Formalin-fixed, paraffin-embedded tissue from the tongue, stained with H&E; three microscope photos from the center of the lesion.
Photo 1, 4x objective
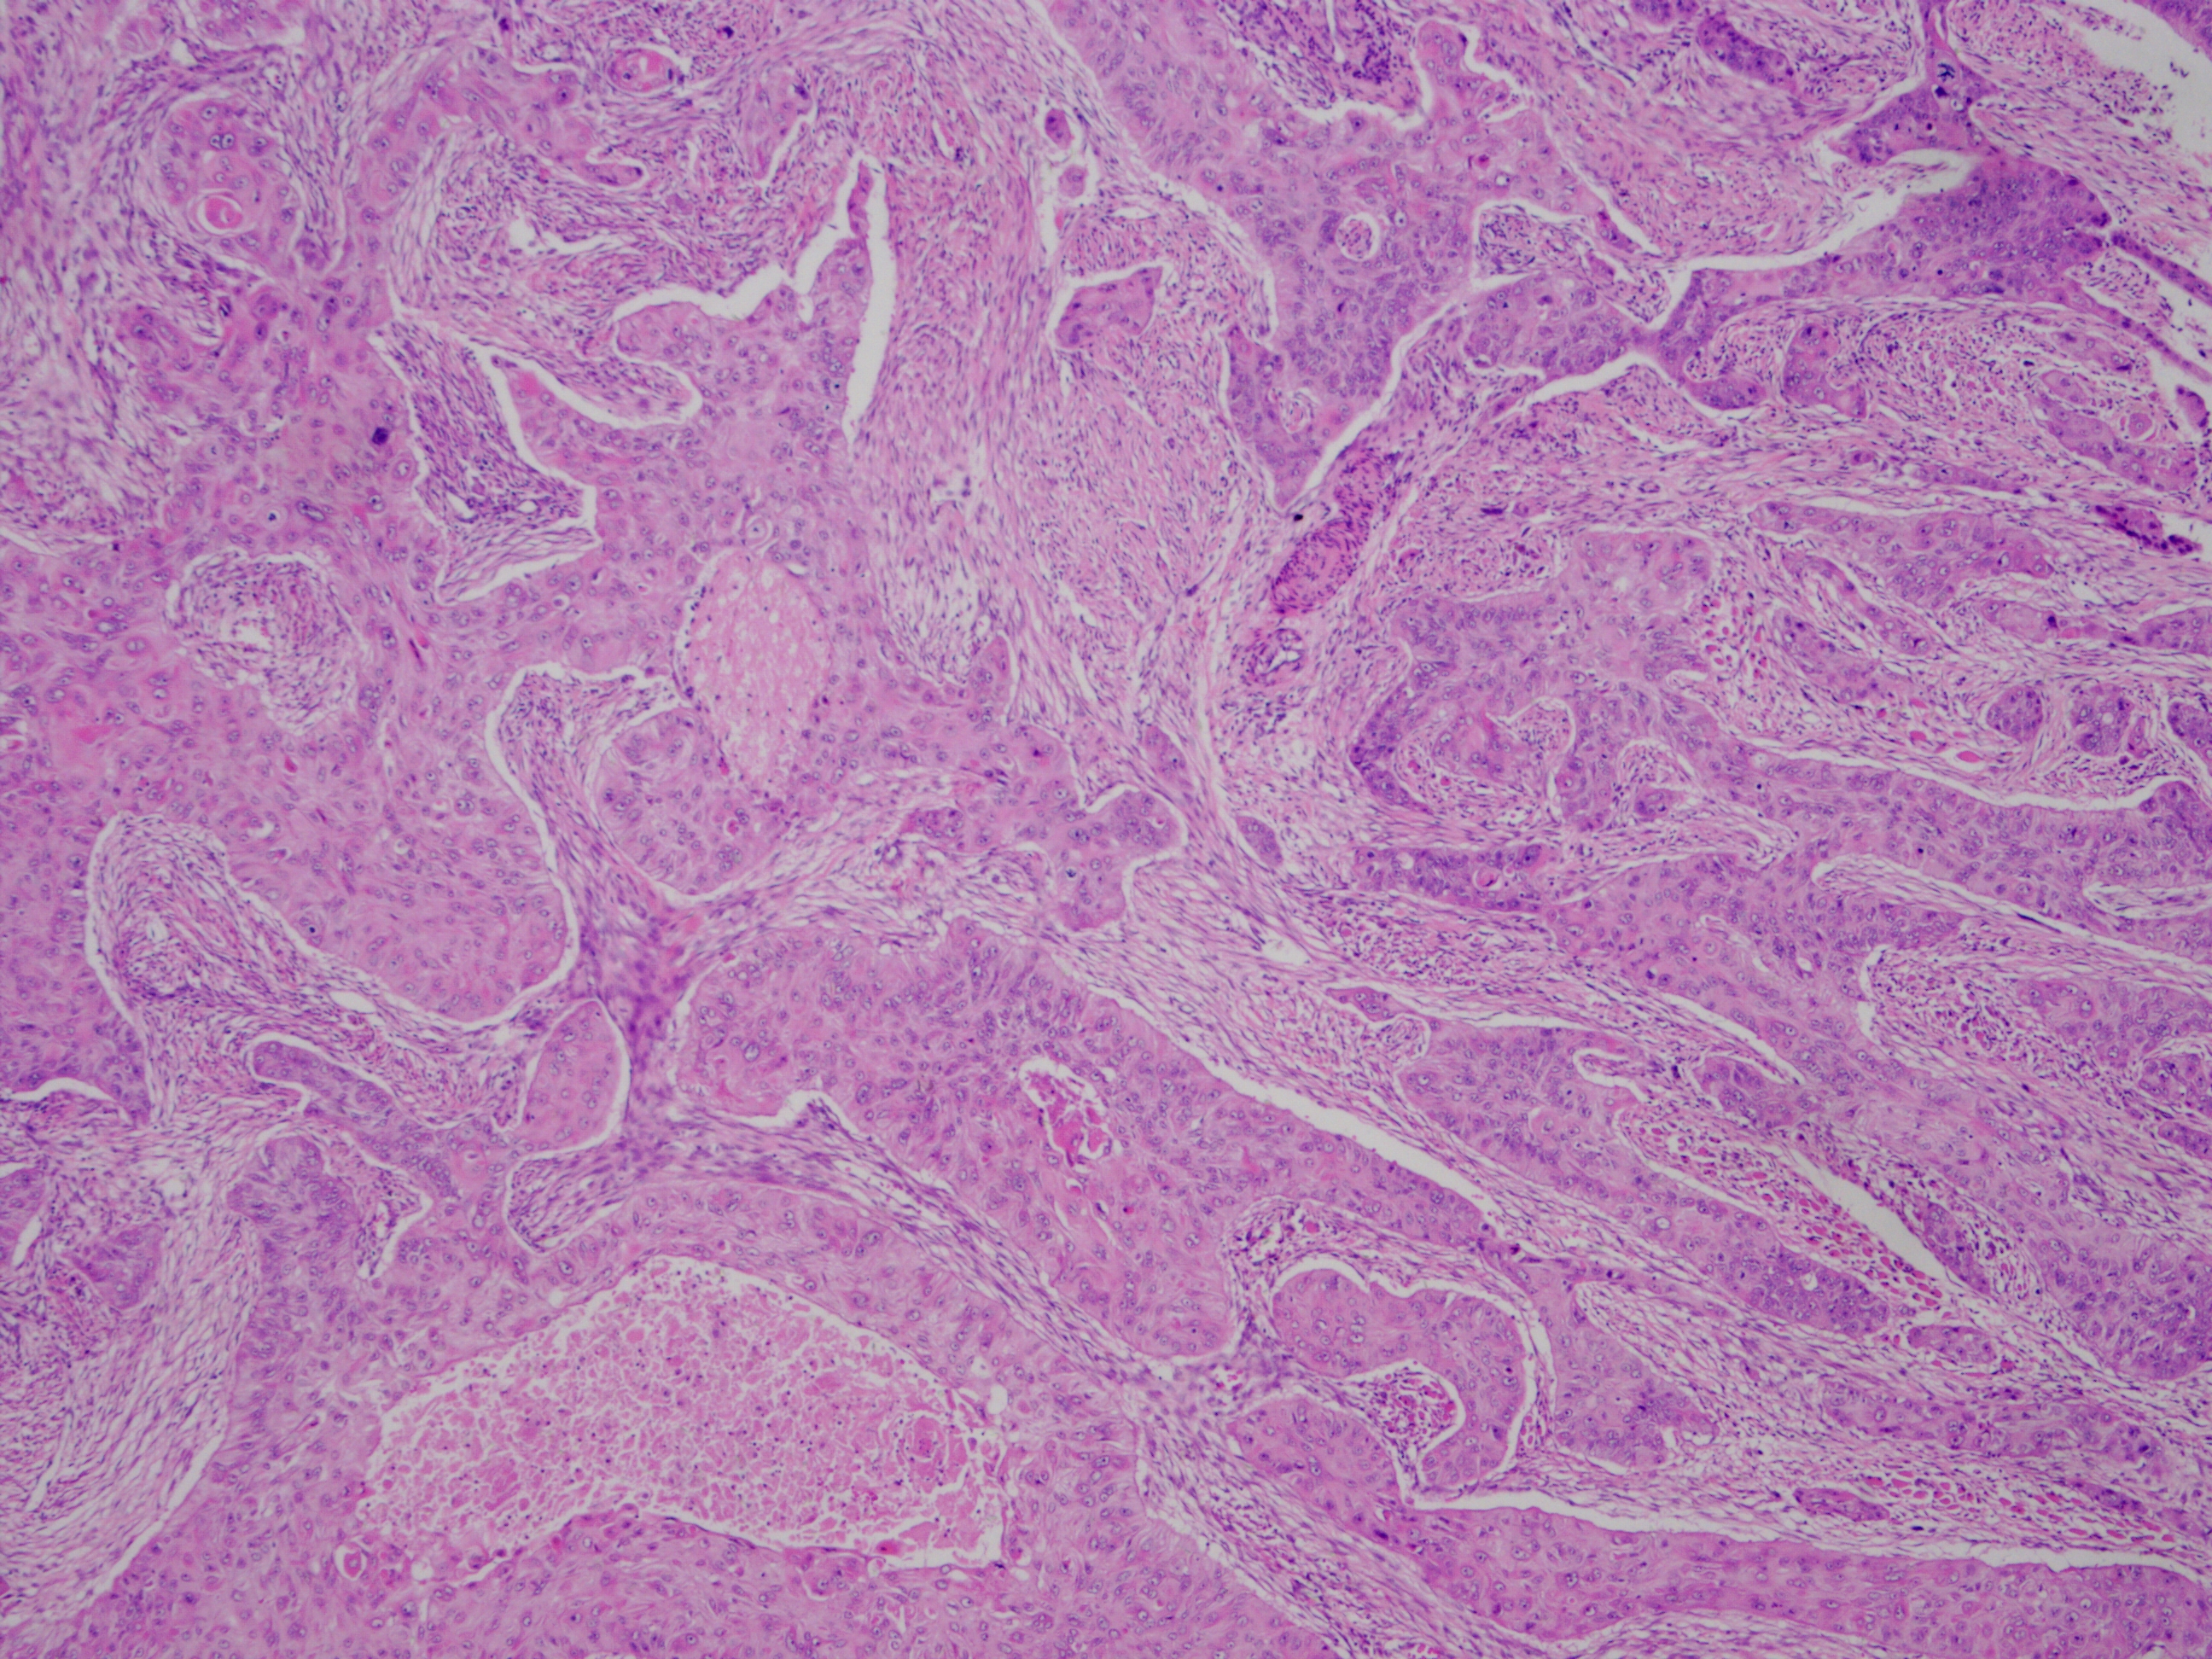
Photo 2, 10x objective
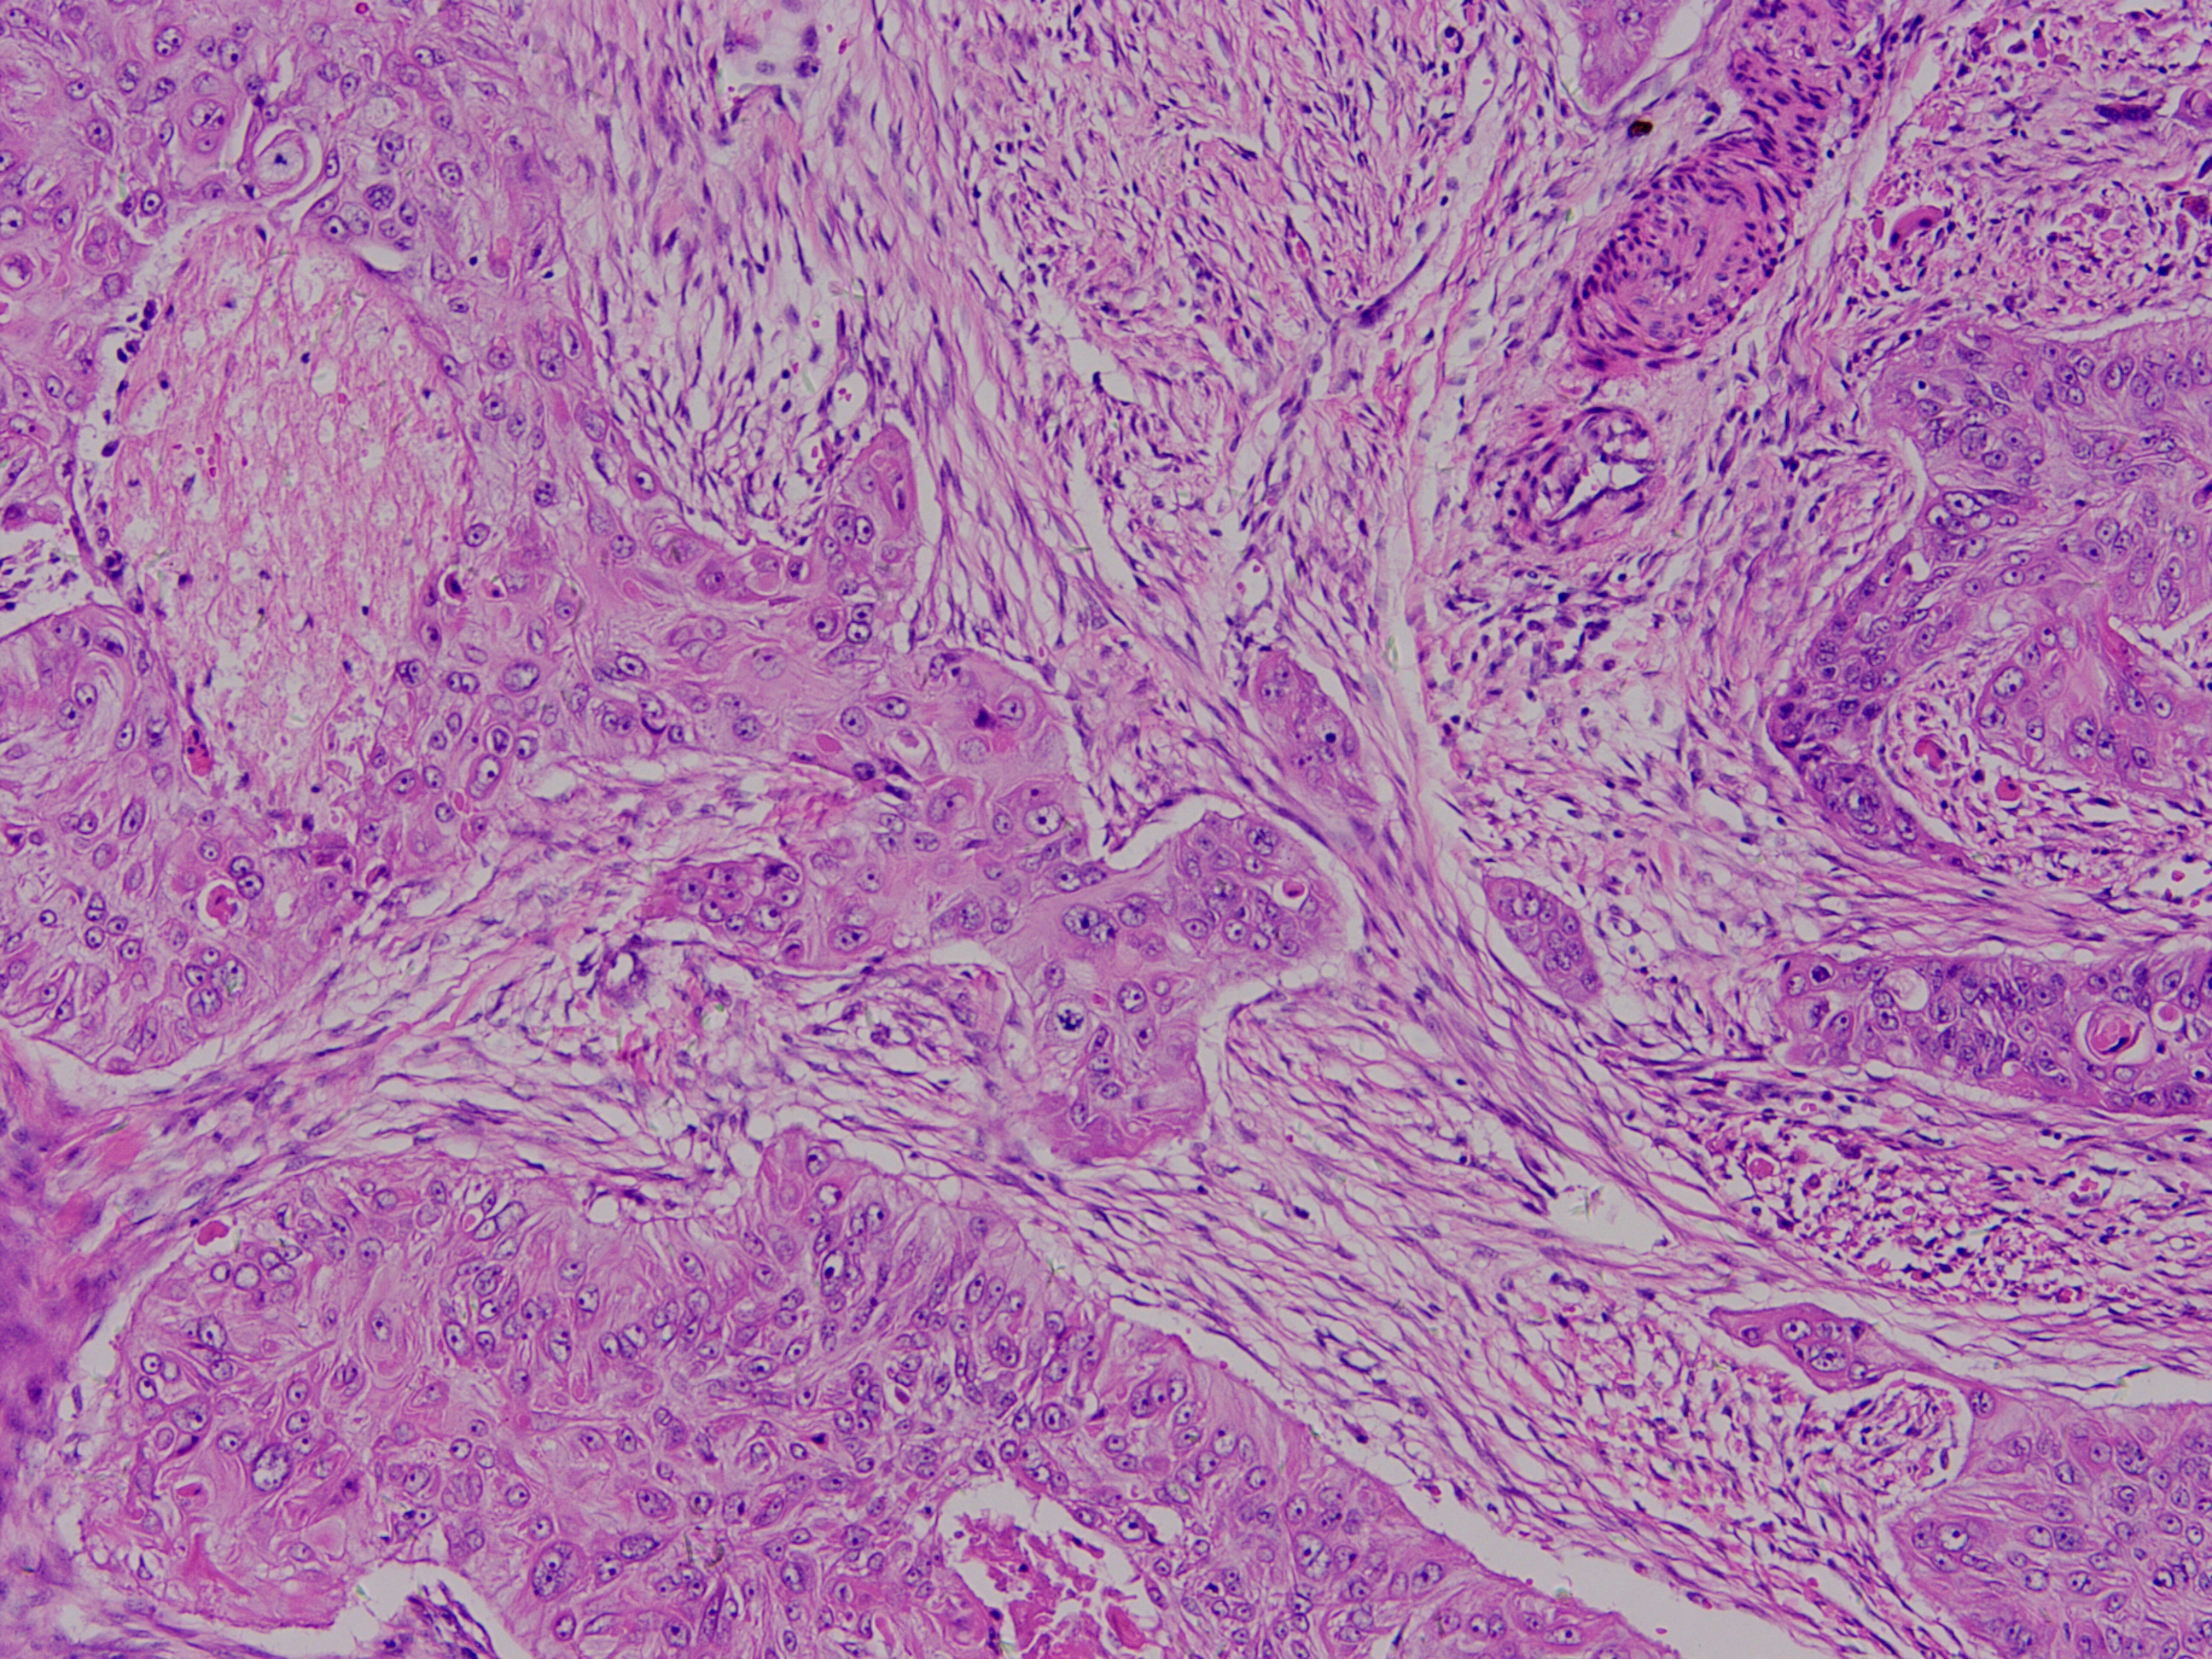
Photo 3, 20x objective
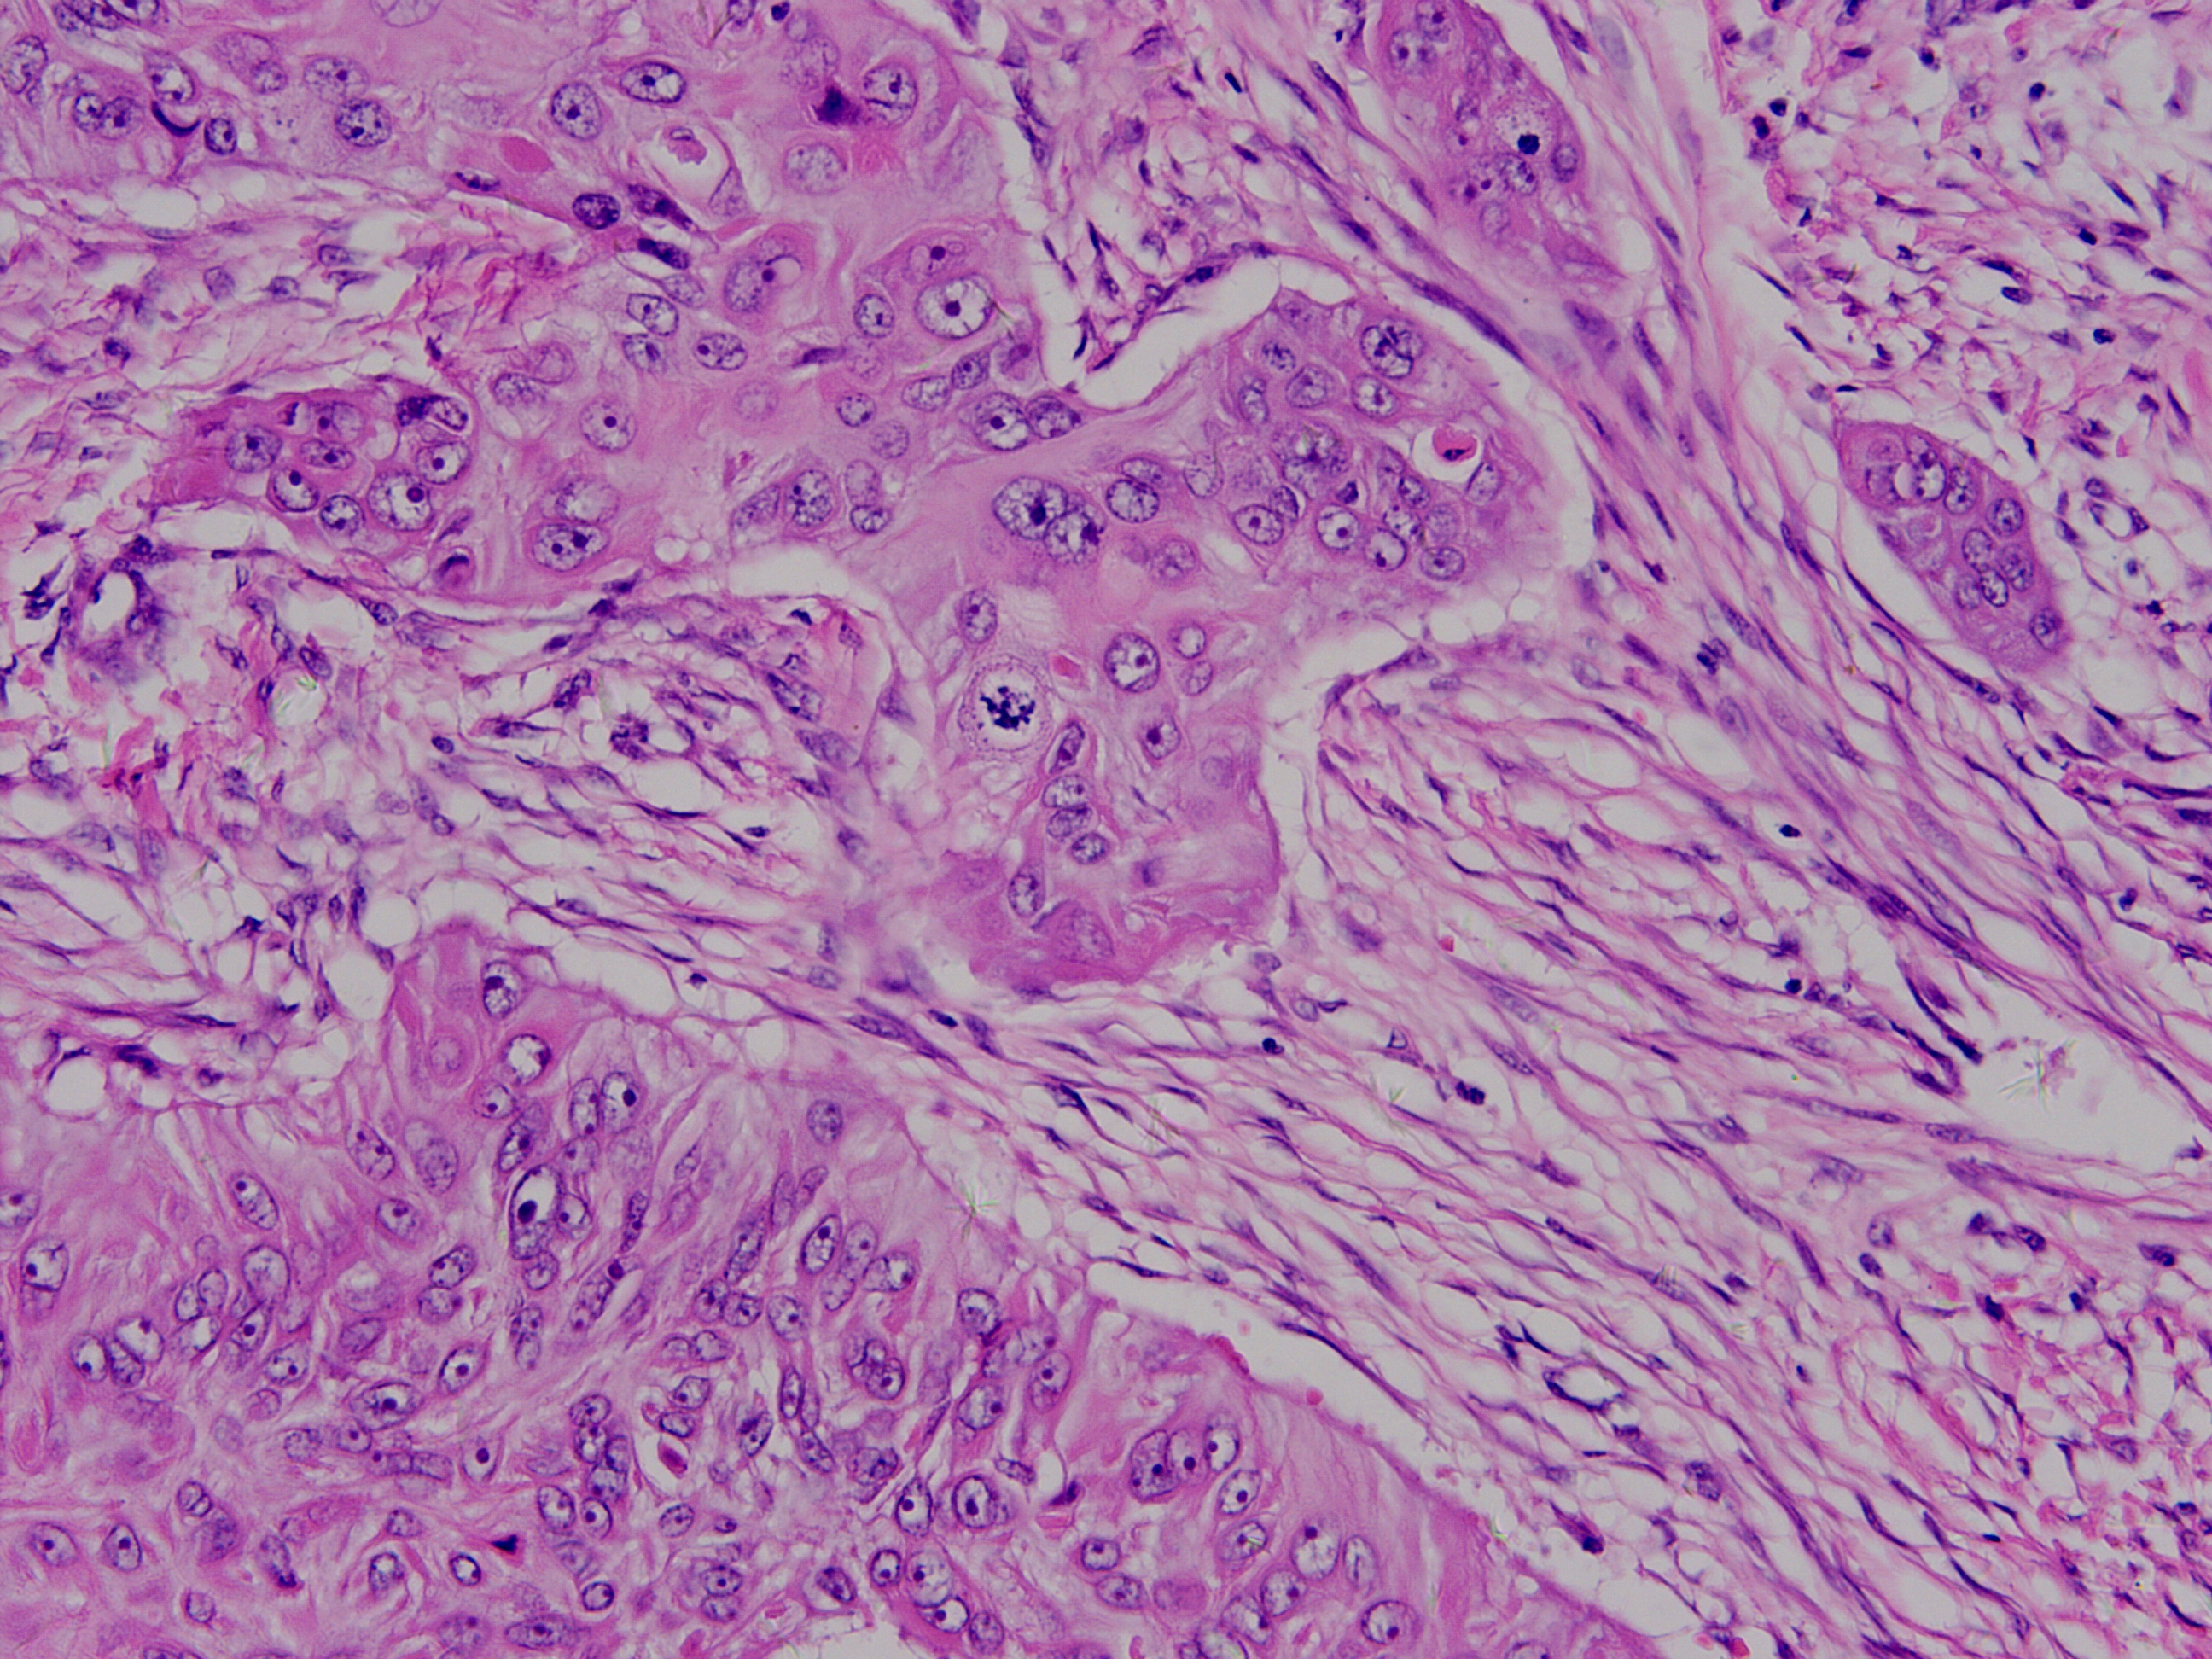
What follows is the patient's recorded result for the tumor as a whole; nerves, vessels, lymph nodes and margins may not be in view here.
Diagnosis: squamous cell carcinoma
Histologic grade: moderately differentiated
Perineural invasion: not recorded
Vascular invasion: not recorded
Regional lymph node metastasis: present
Resection margin: negative